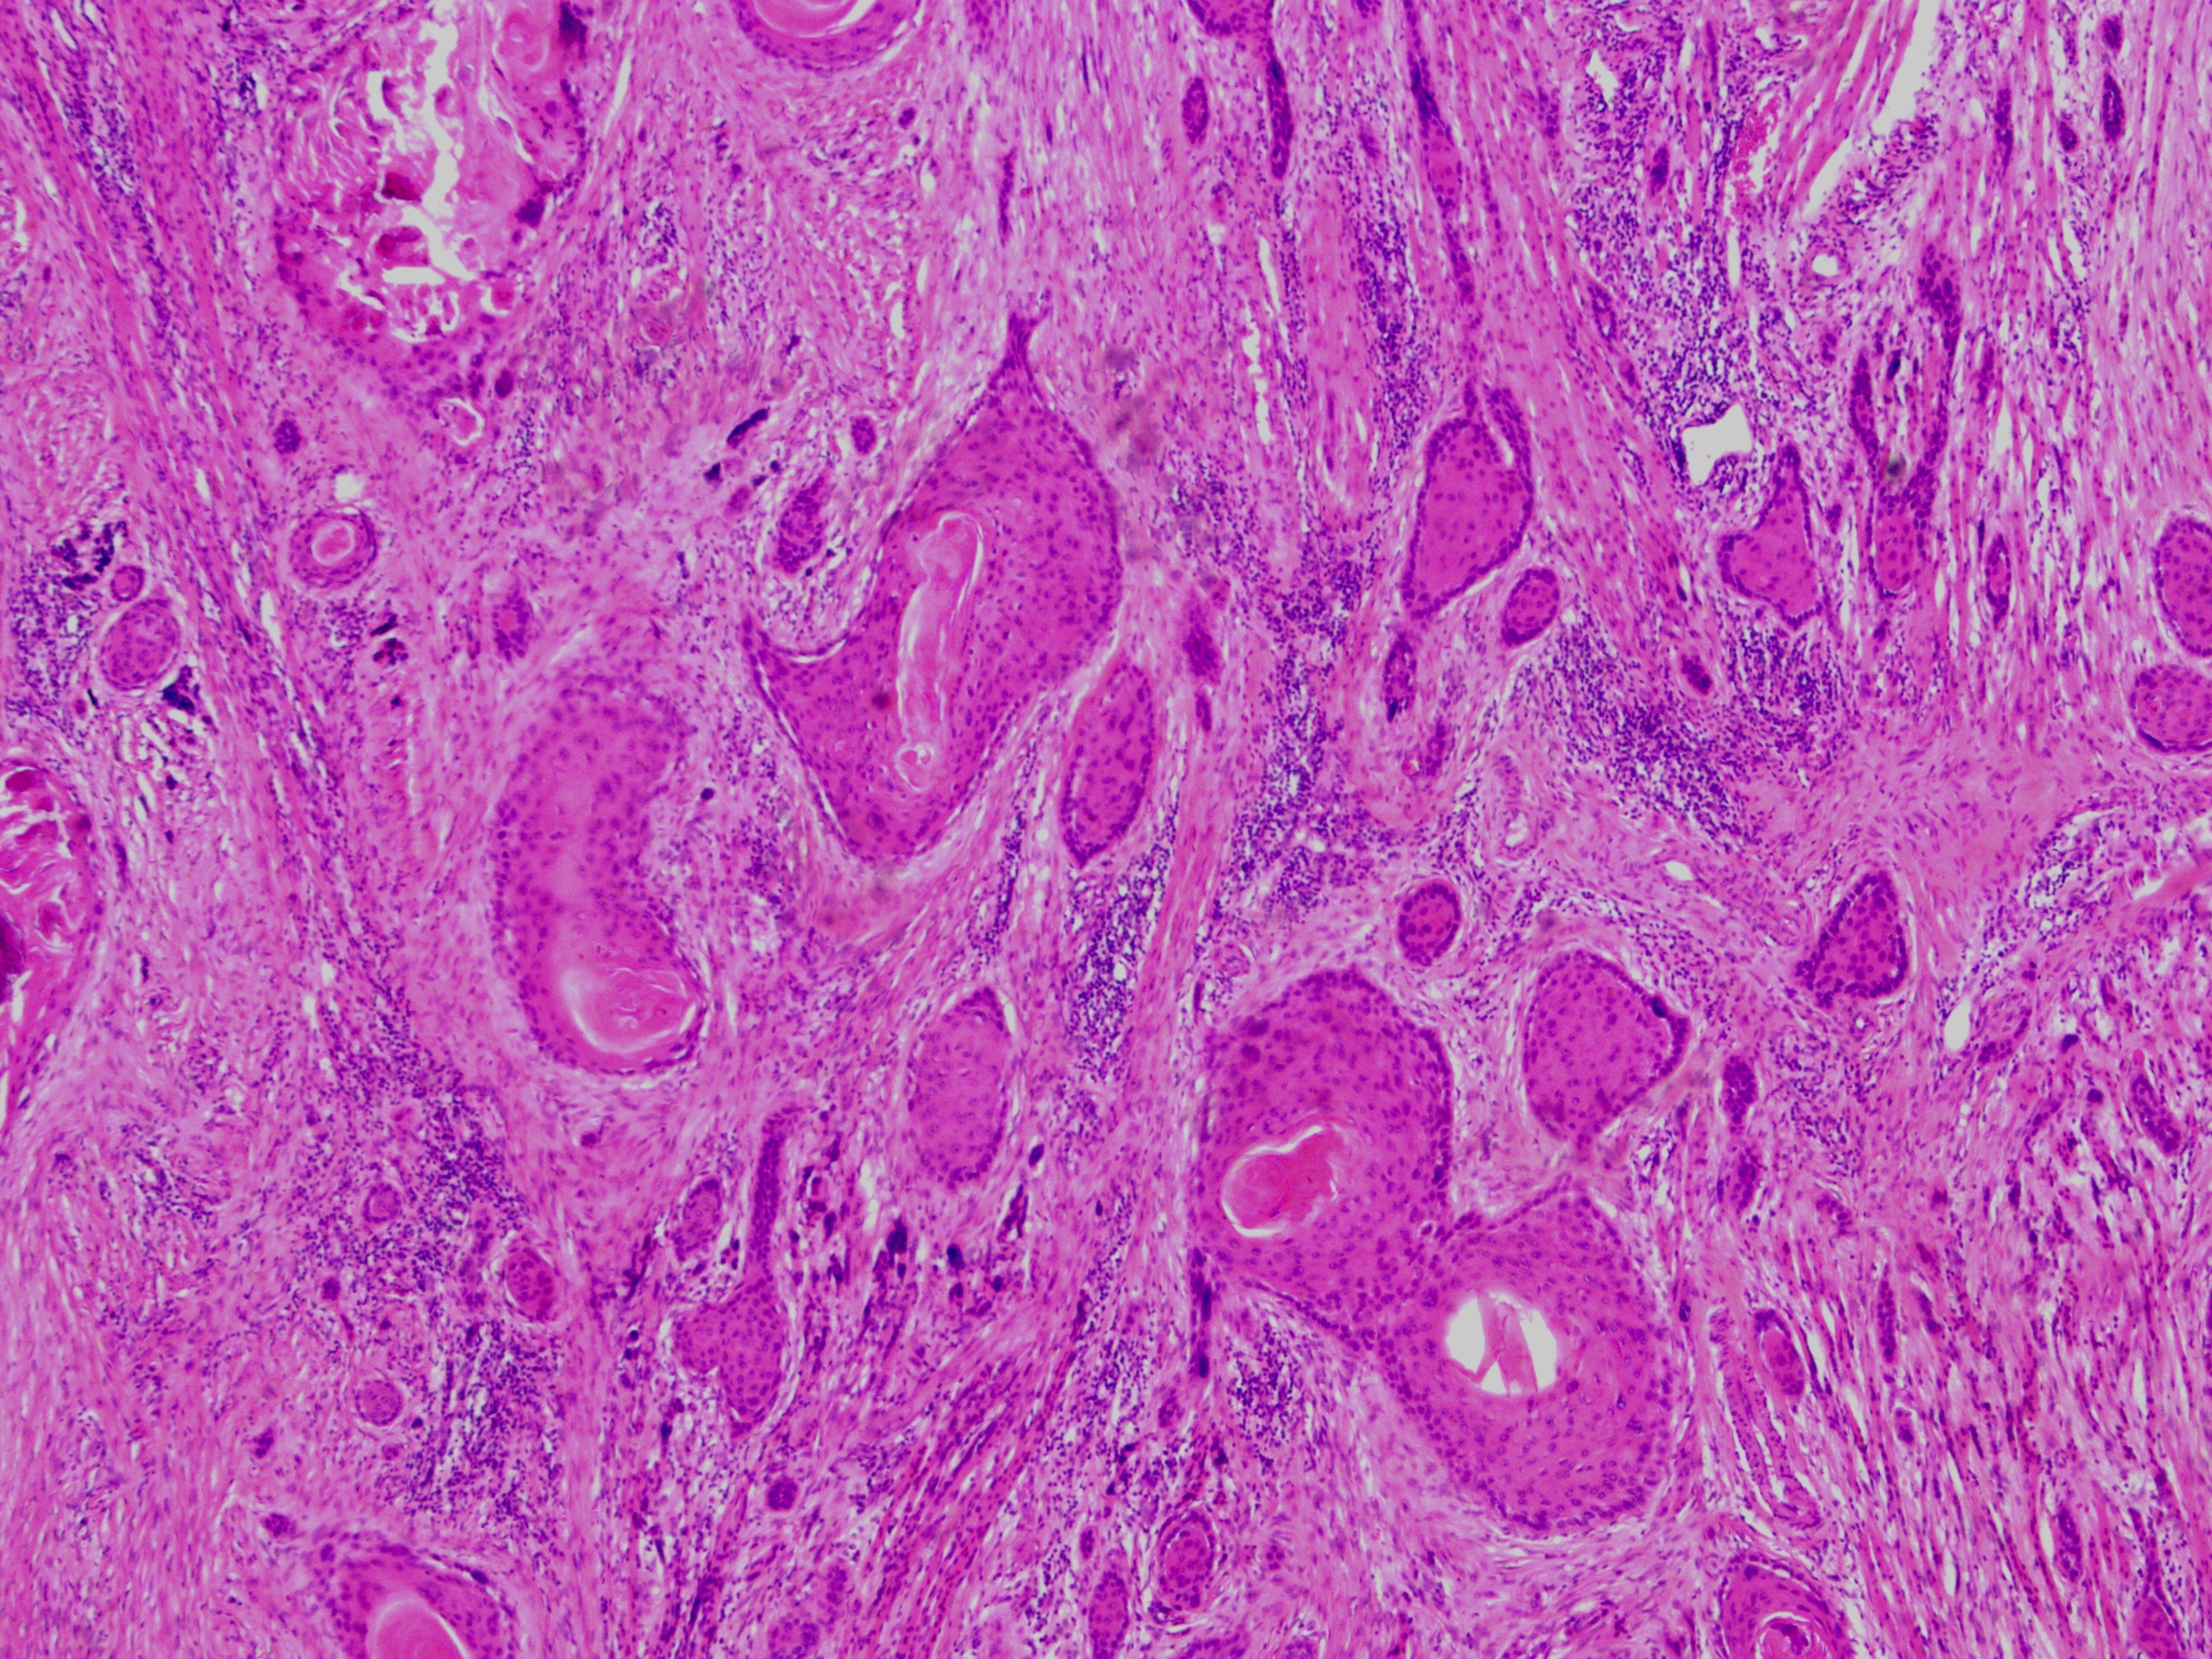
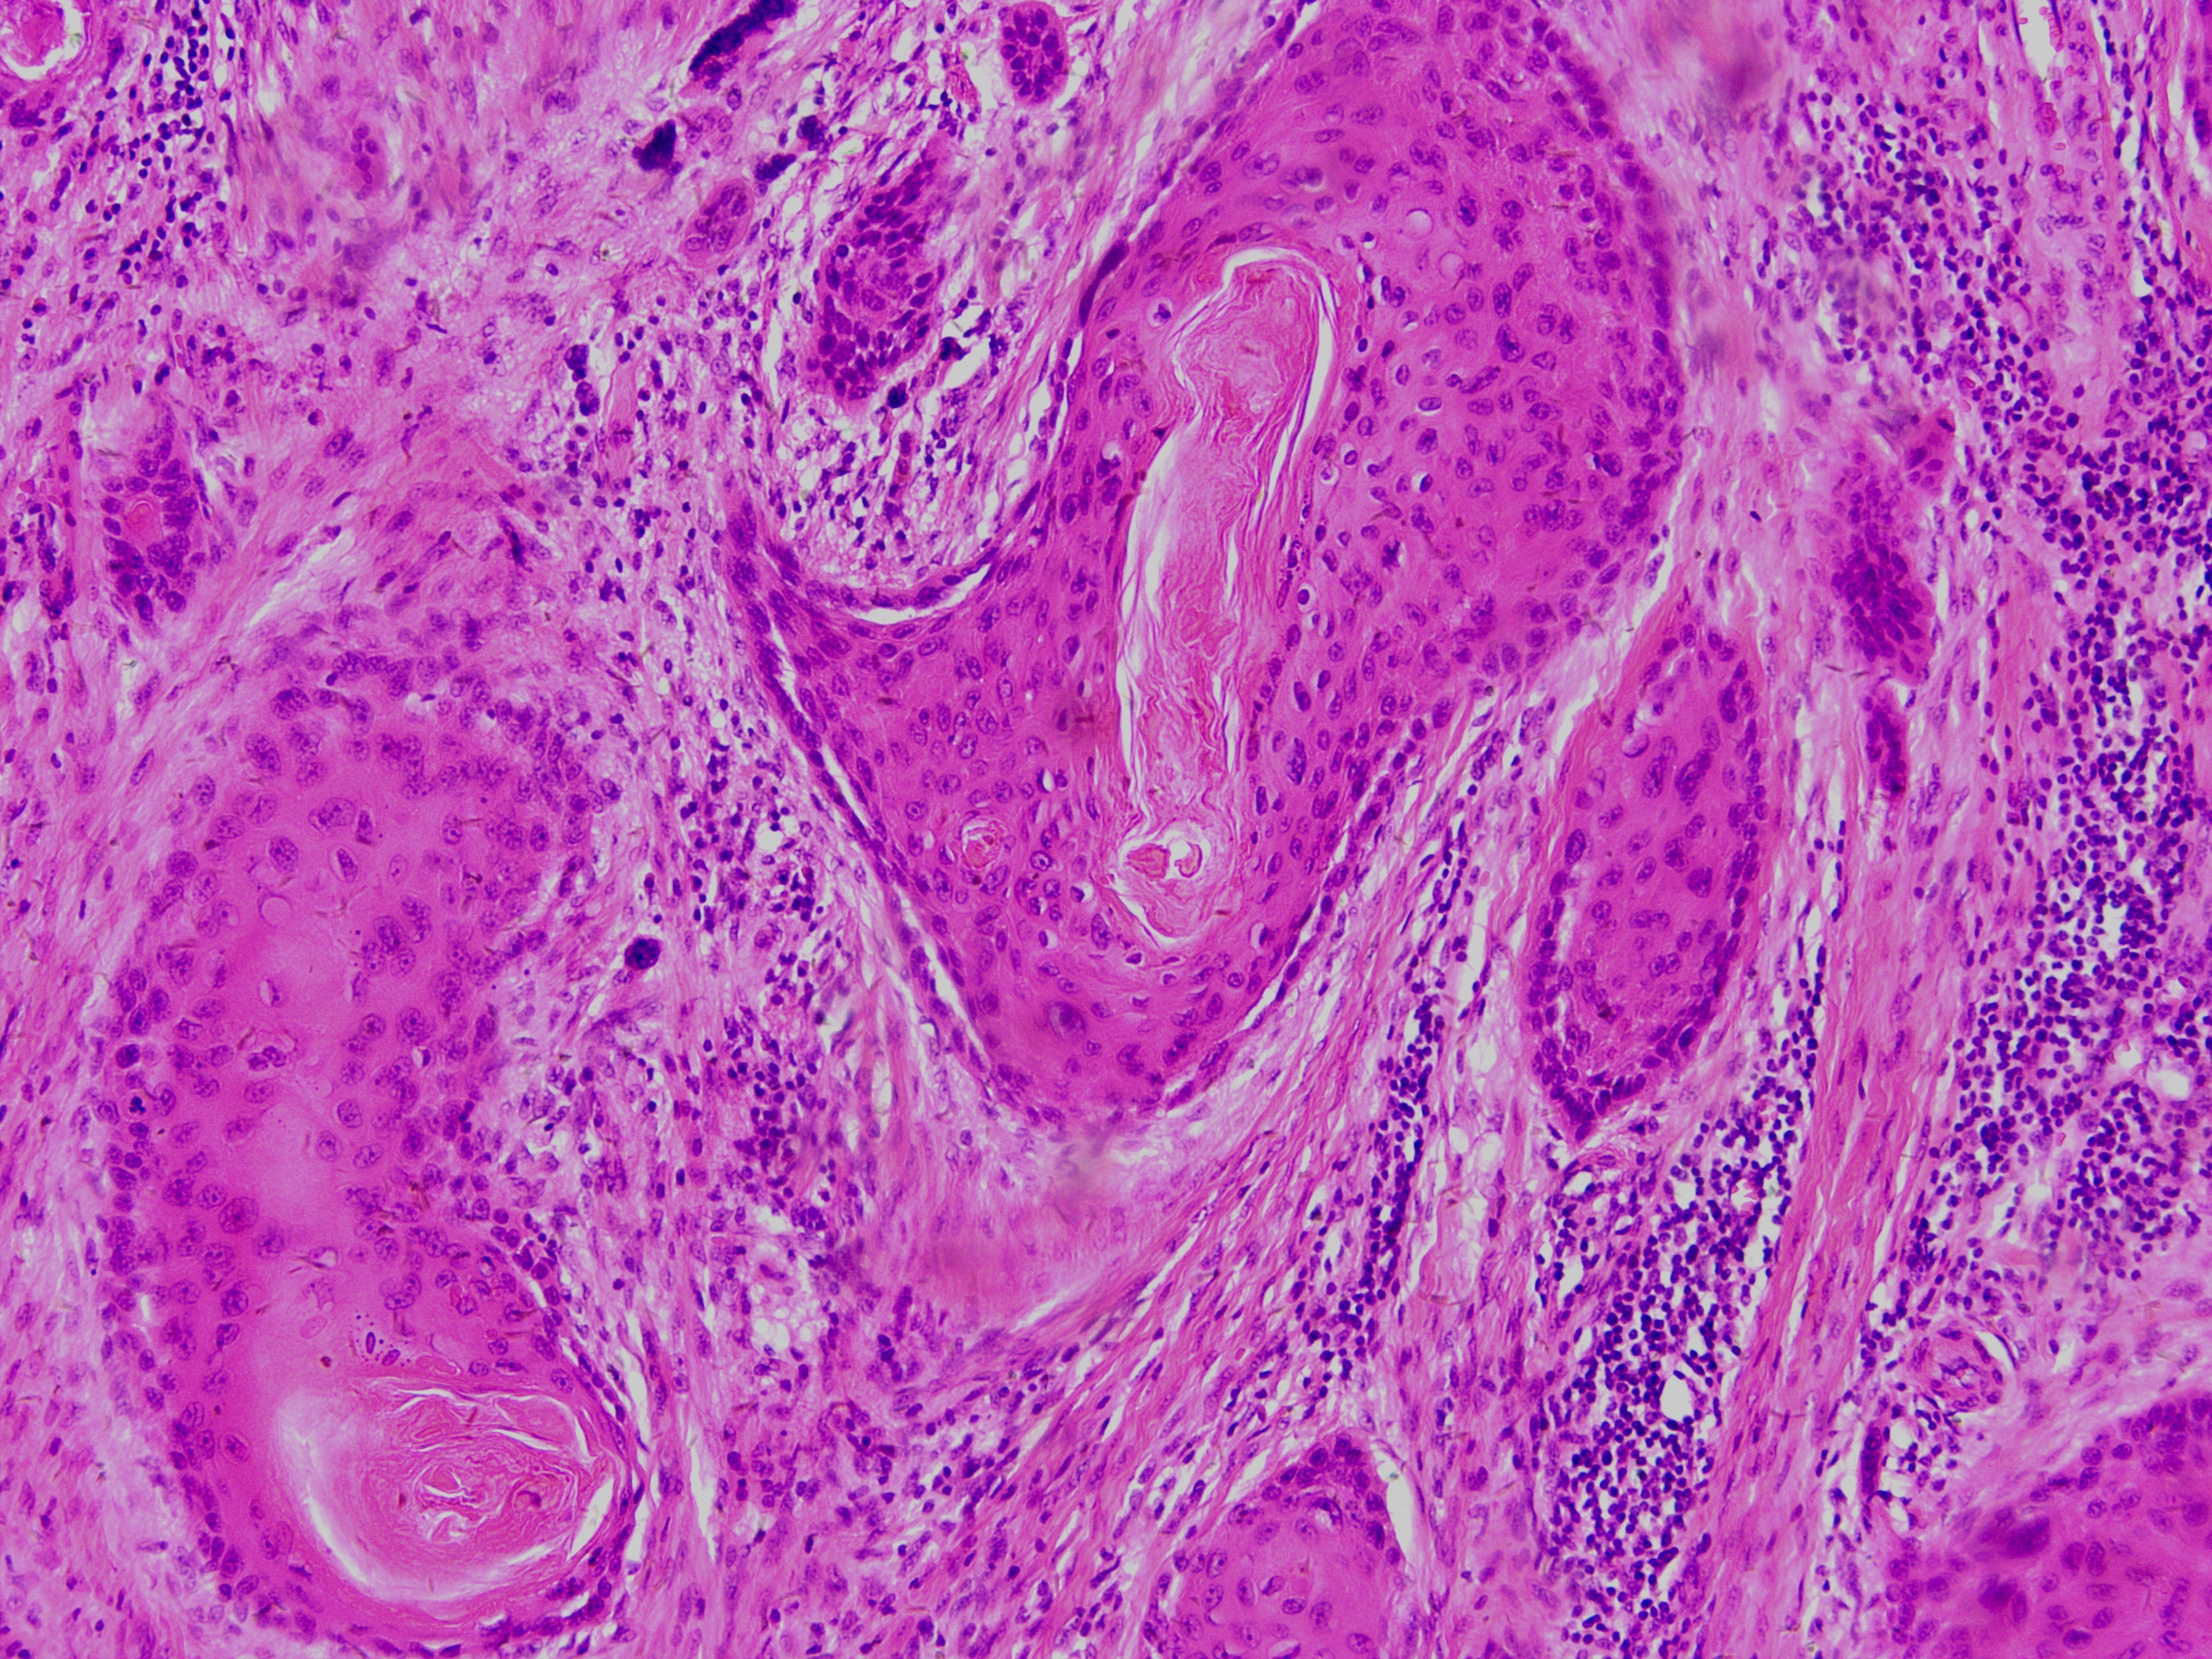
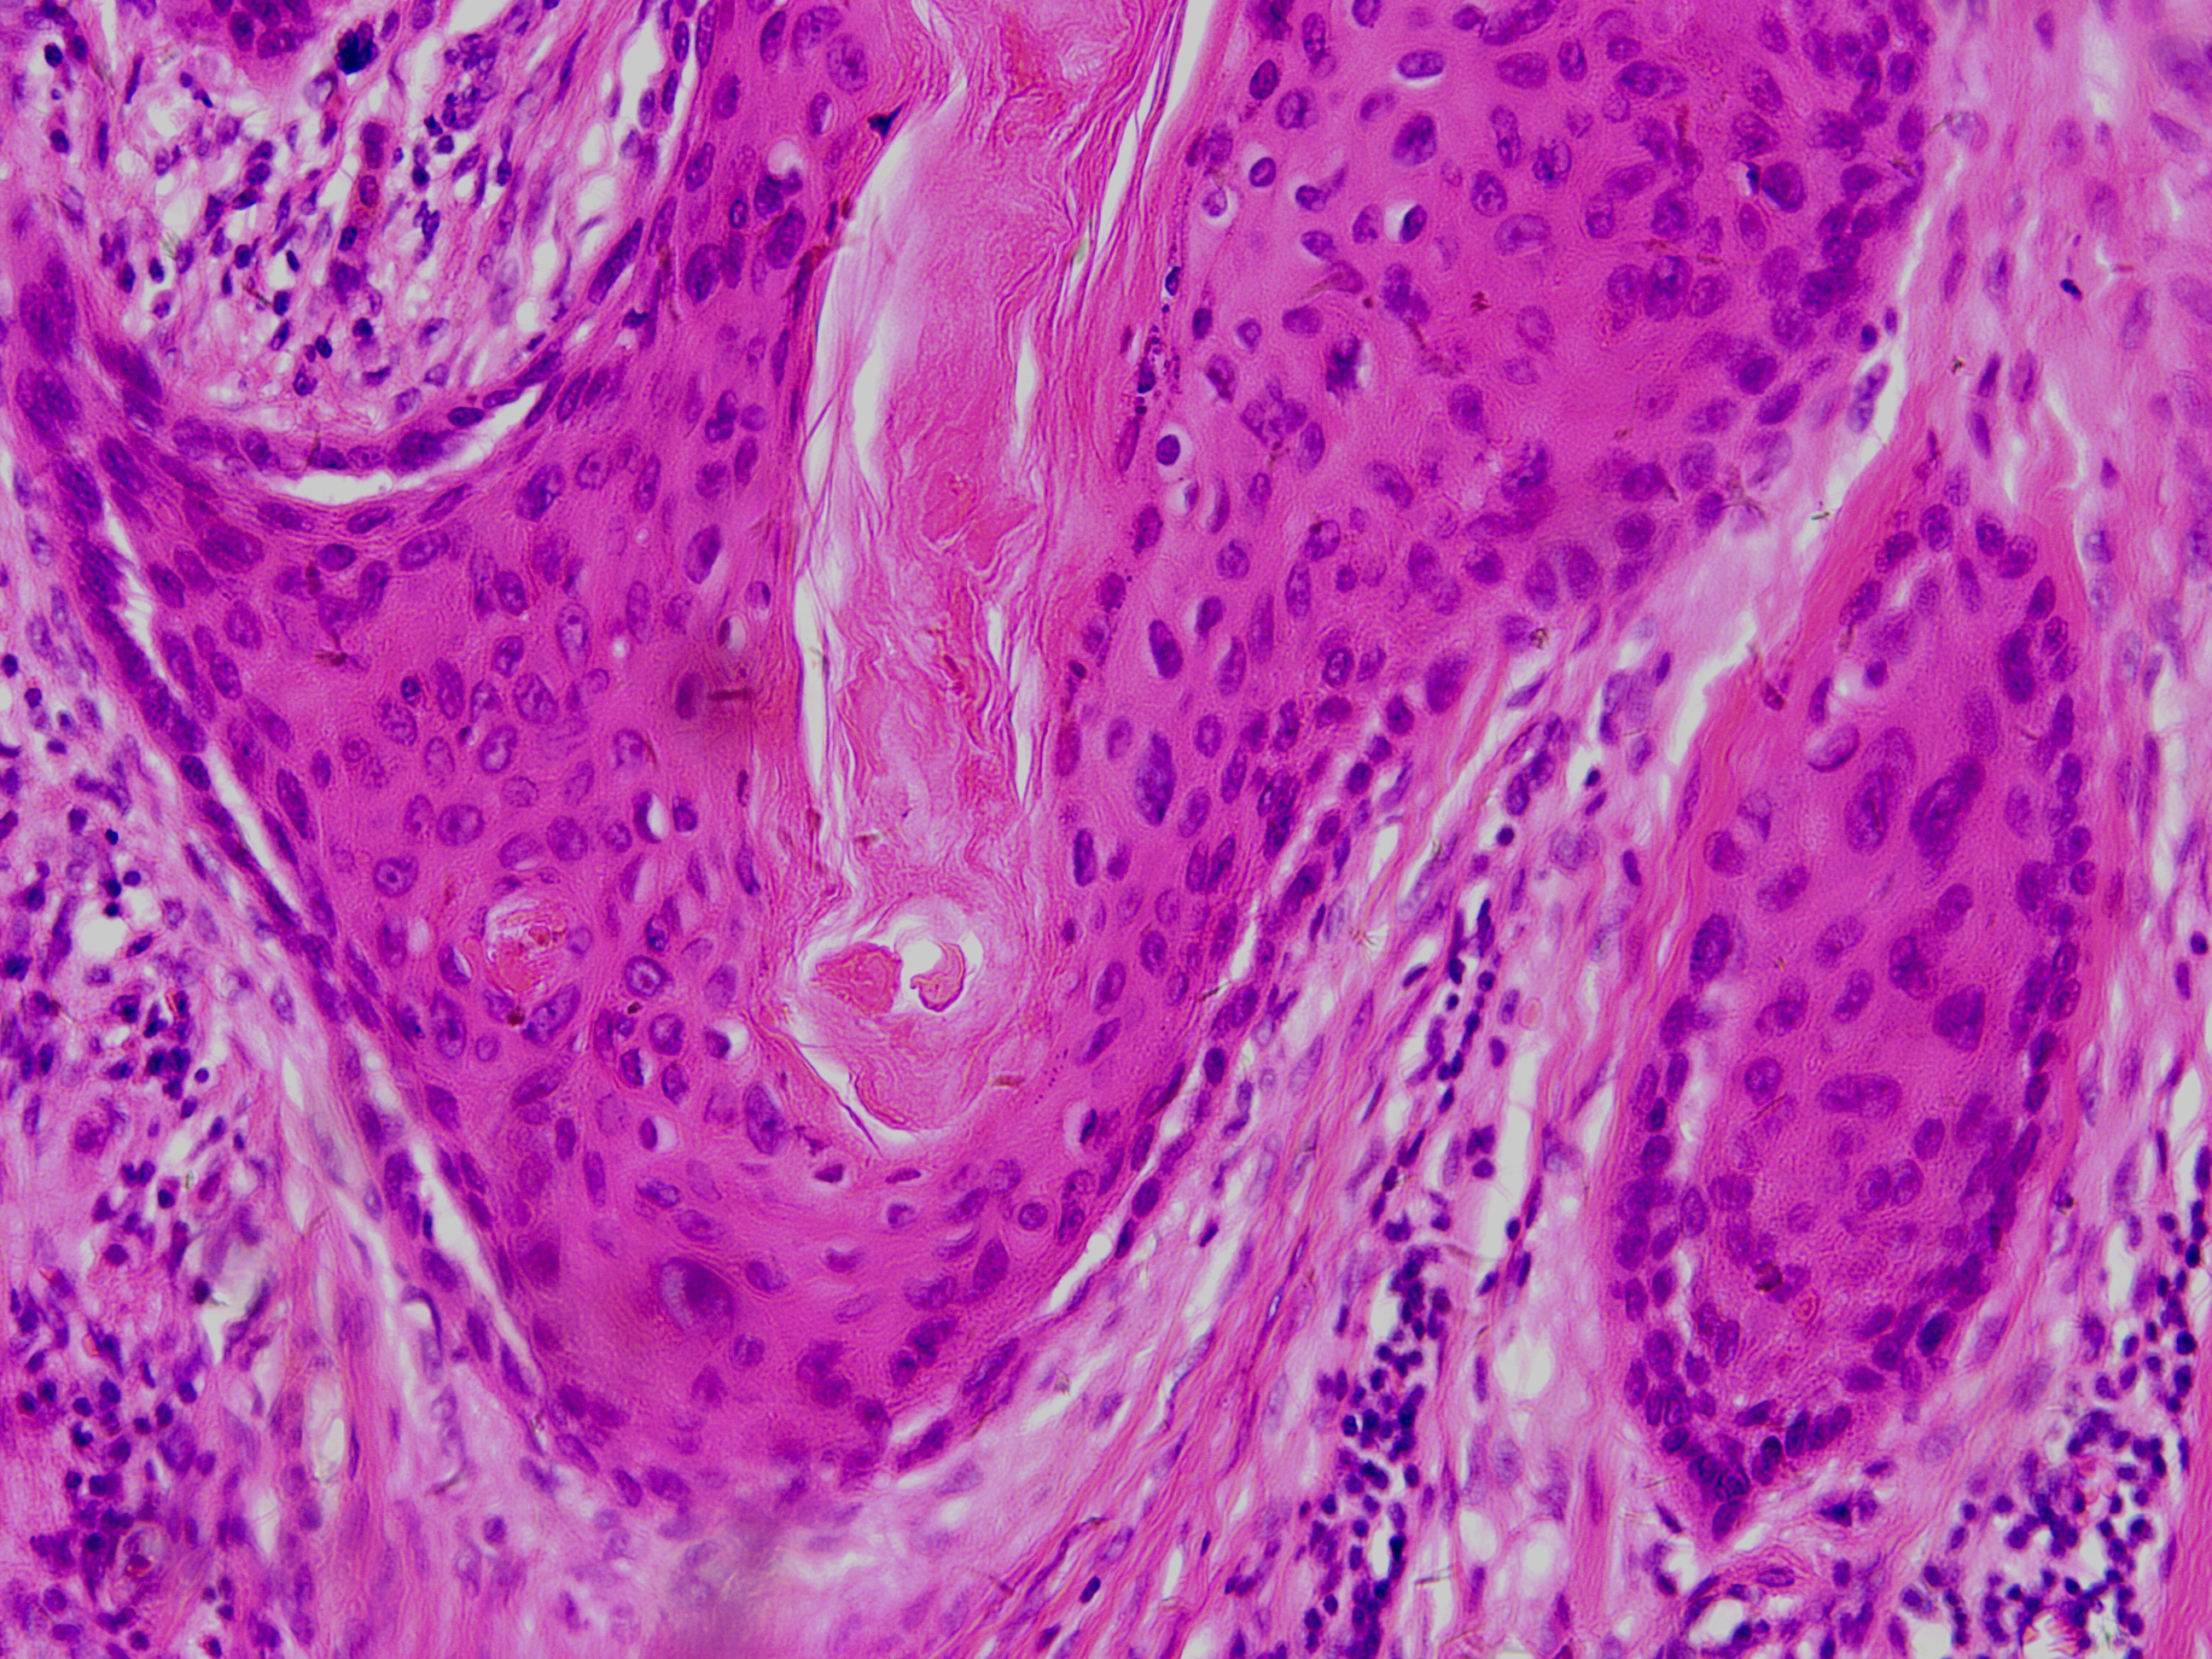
Three views of one area at ×40, ×100 and ×200, in that order: a lesion removed from the gingiva or jaw, stained with H&E, showing the center of the lesion.
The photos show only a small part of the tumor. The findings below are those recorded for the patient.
The patient's tumor was reported as moderately differentiated squamous cell carcinoma (G2). No evidence of perineural invasion, intravascular tumor emboli or metastasis to head and neck lymph nodes is recorded. The record gives the resection margin as clear of tumor.